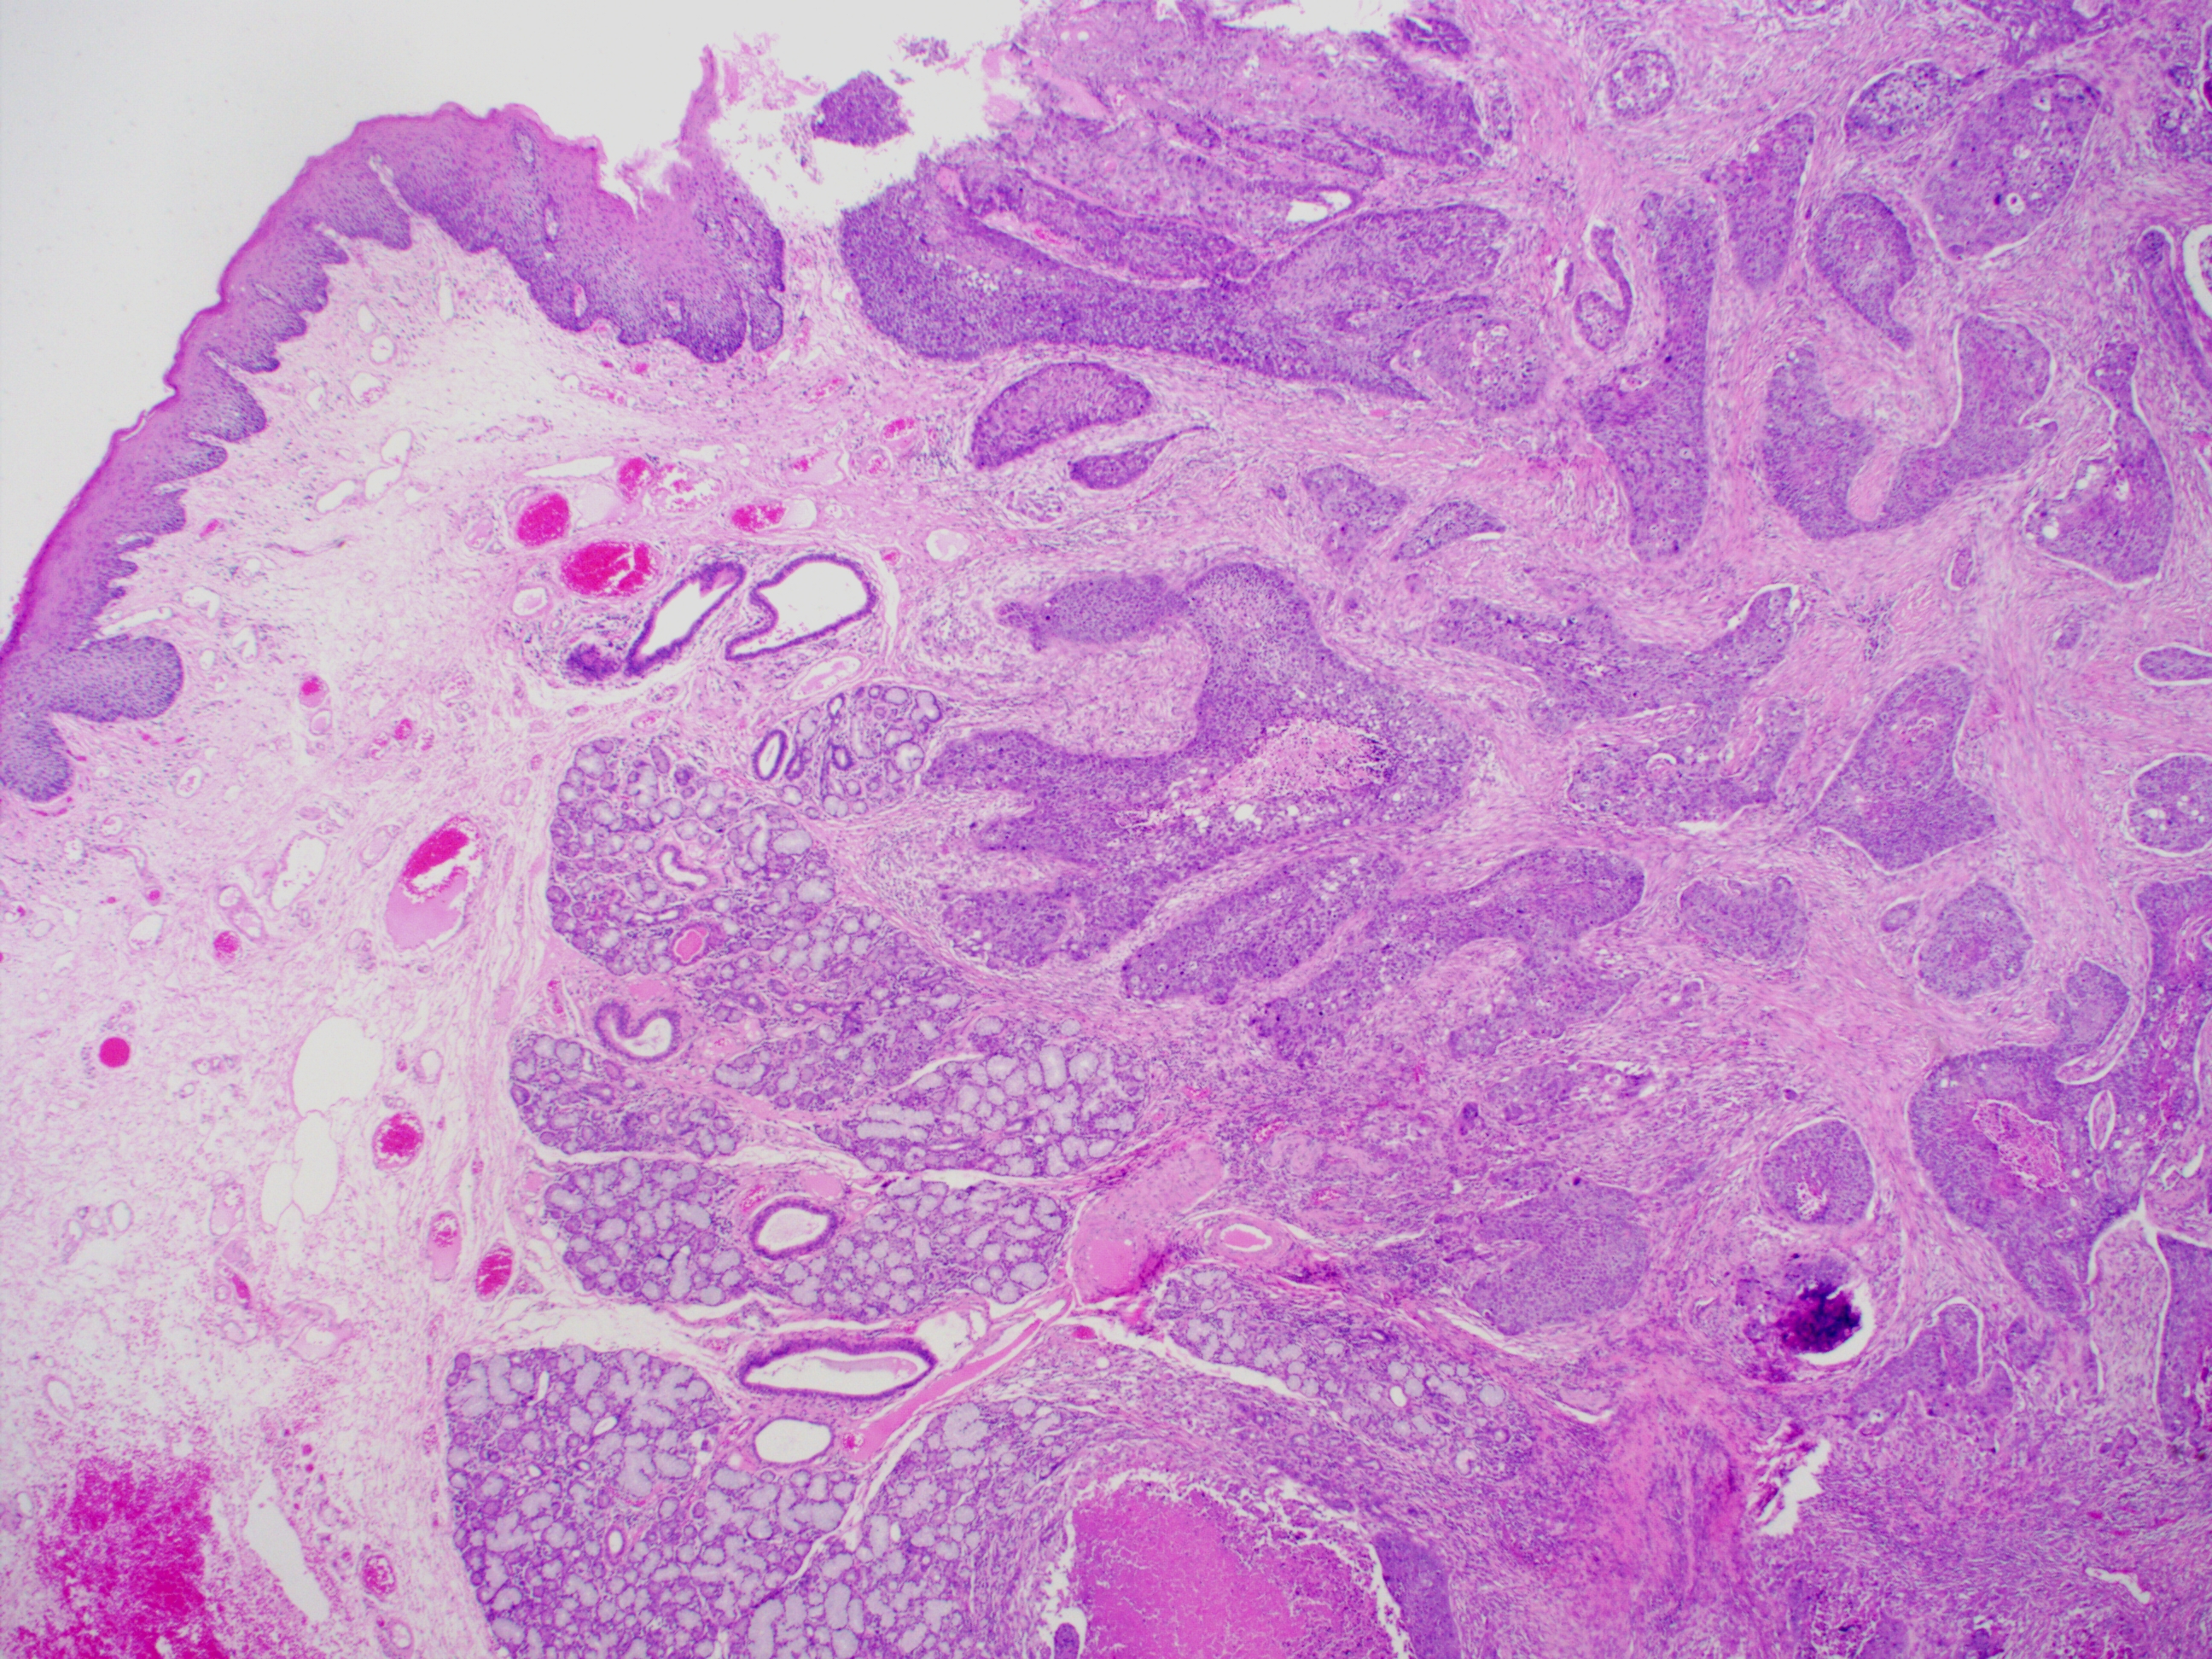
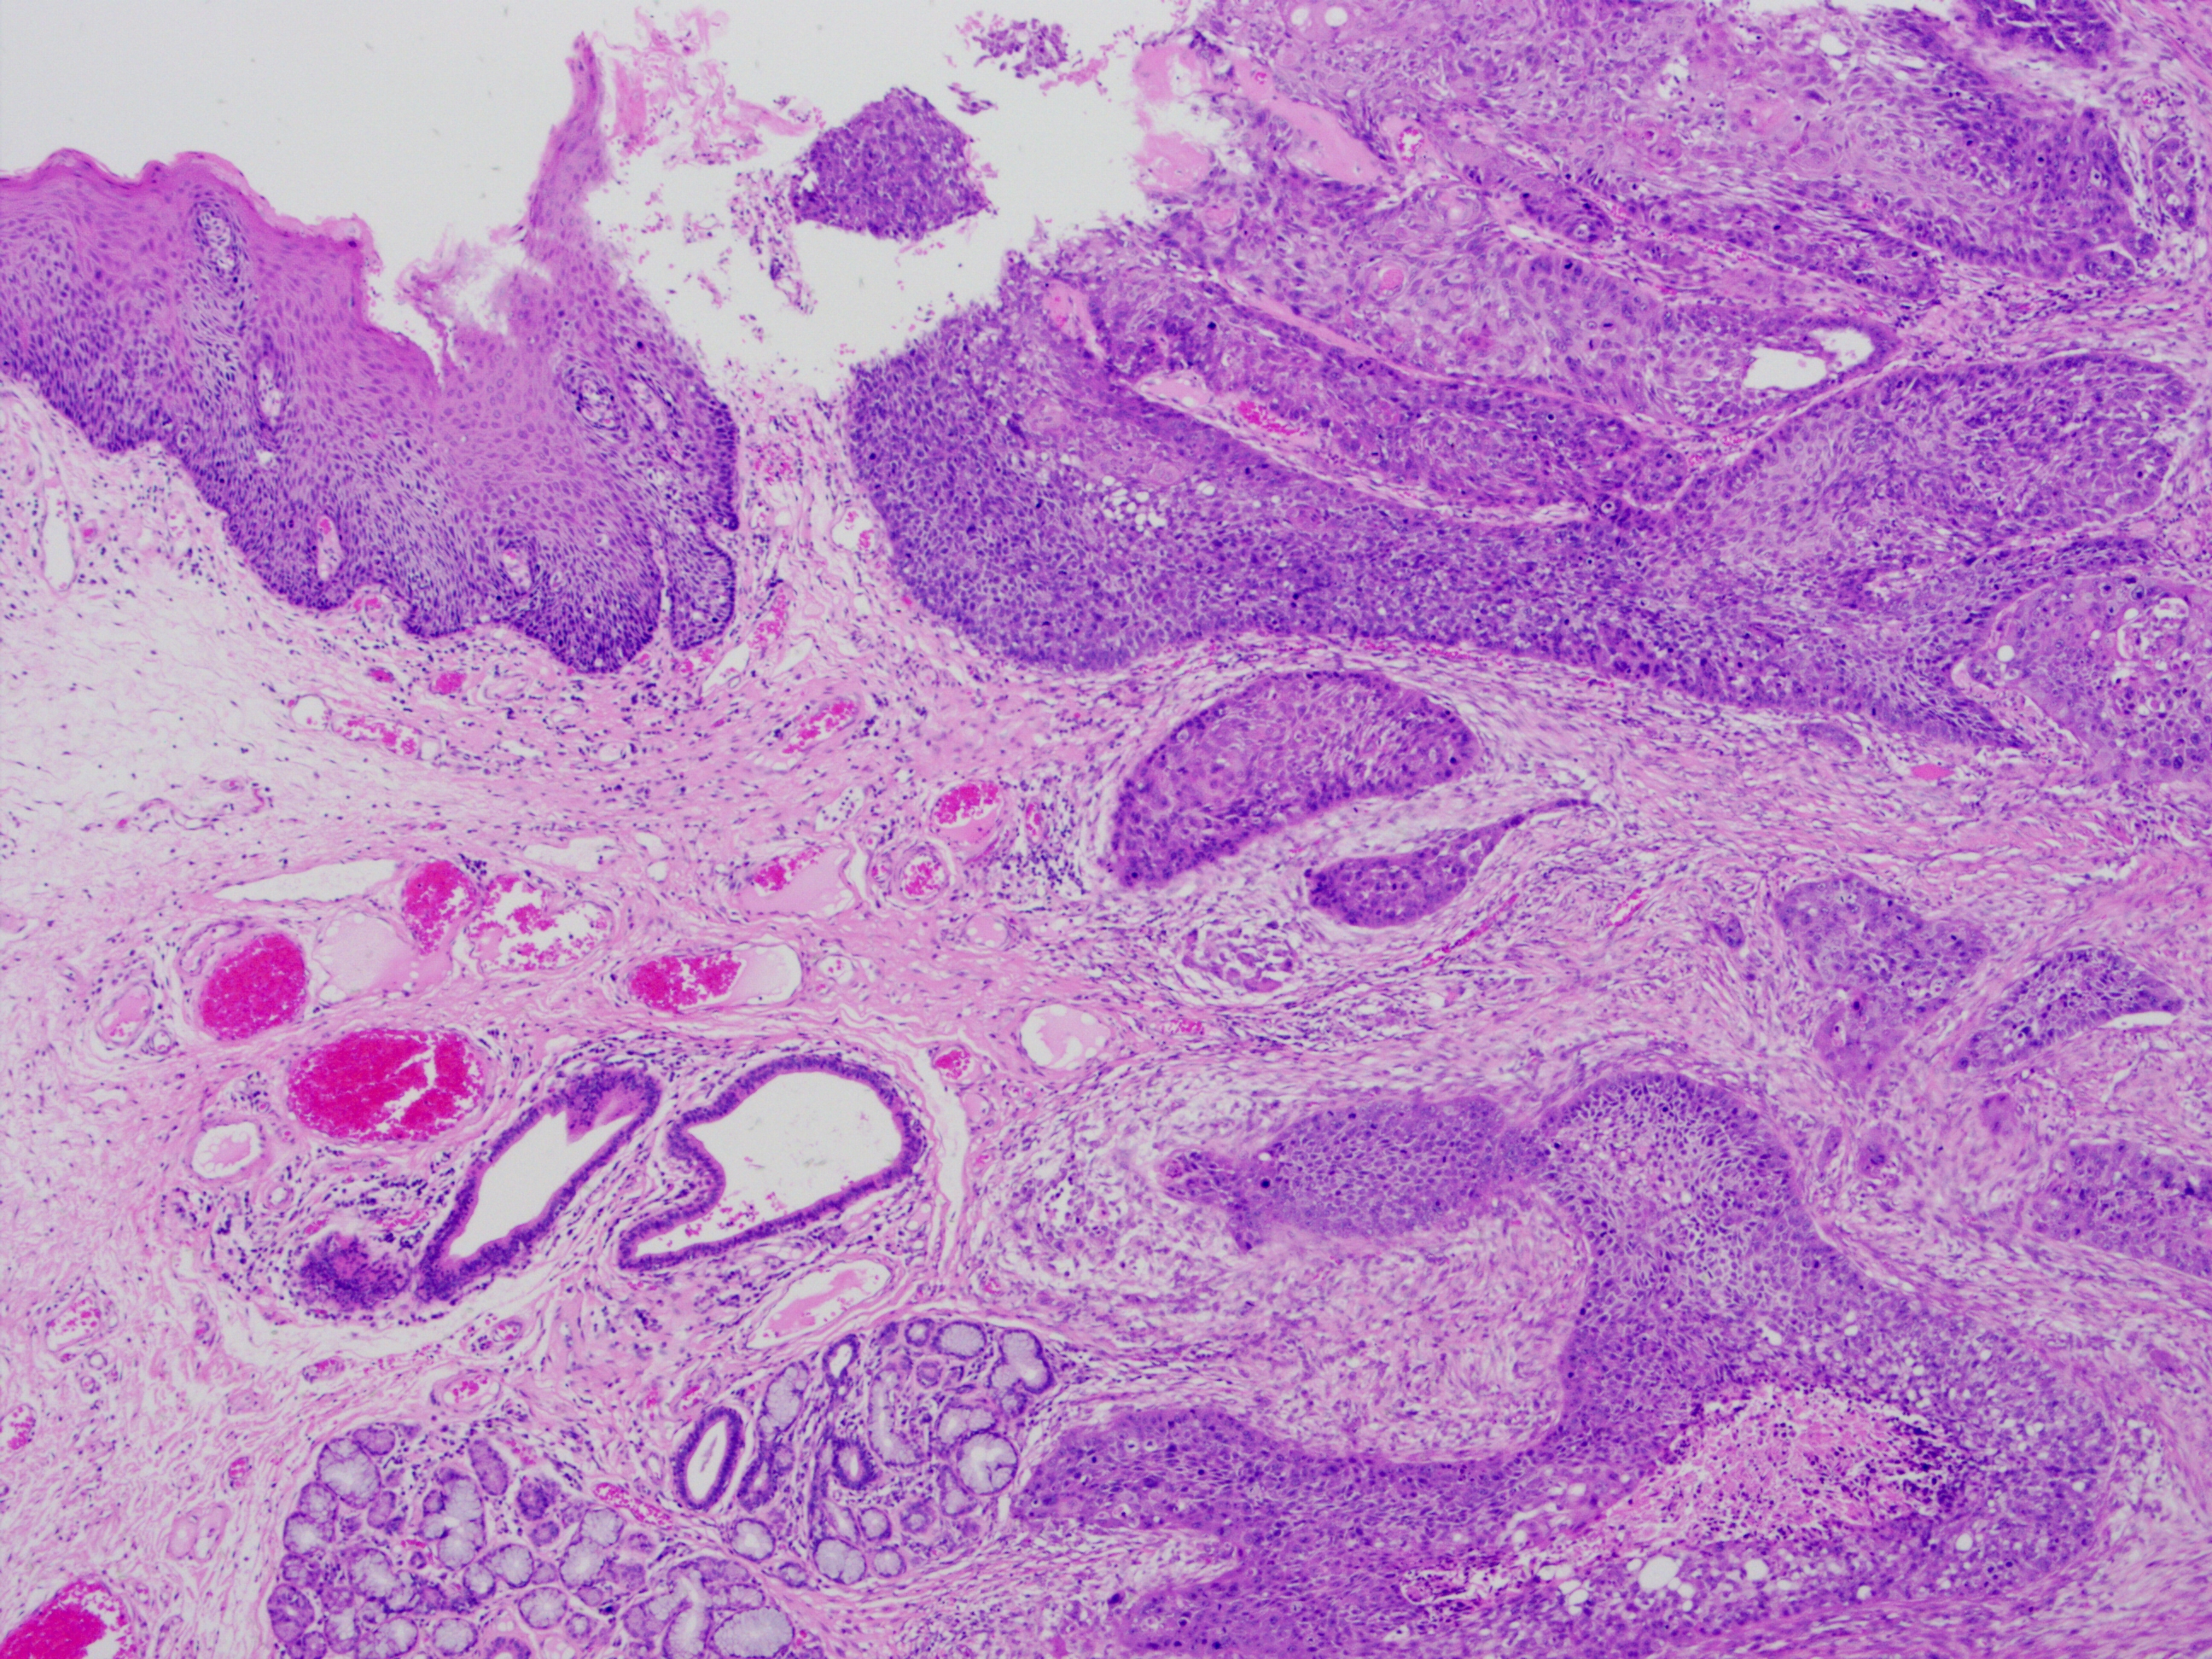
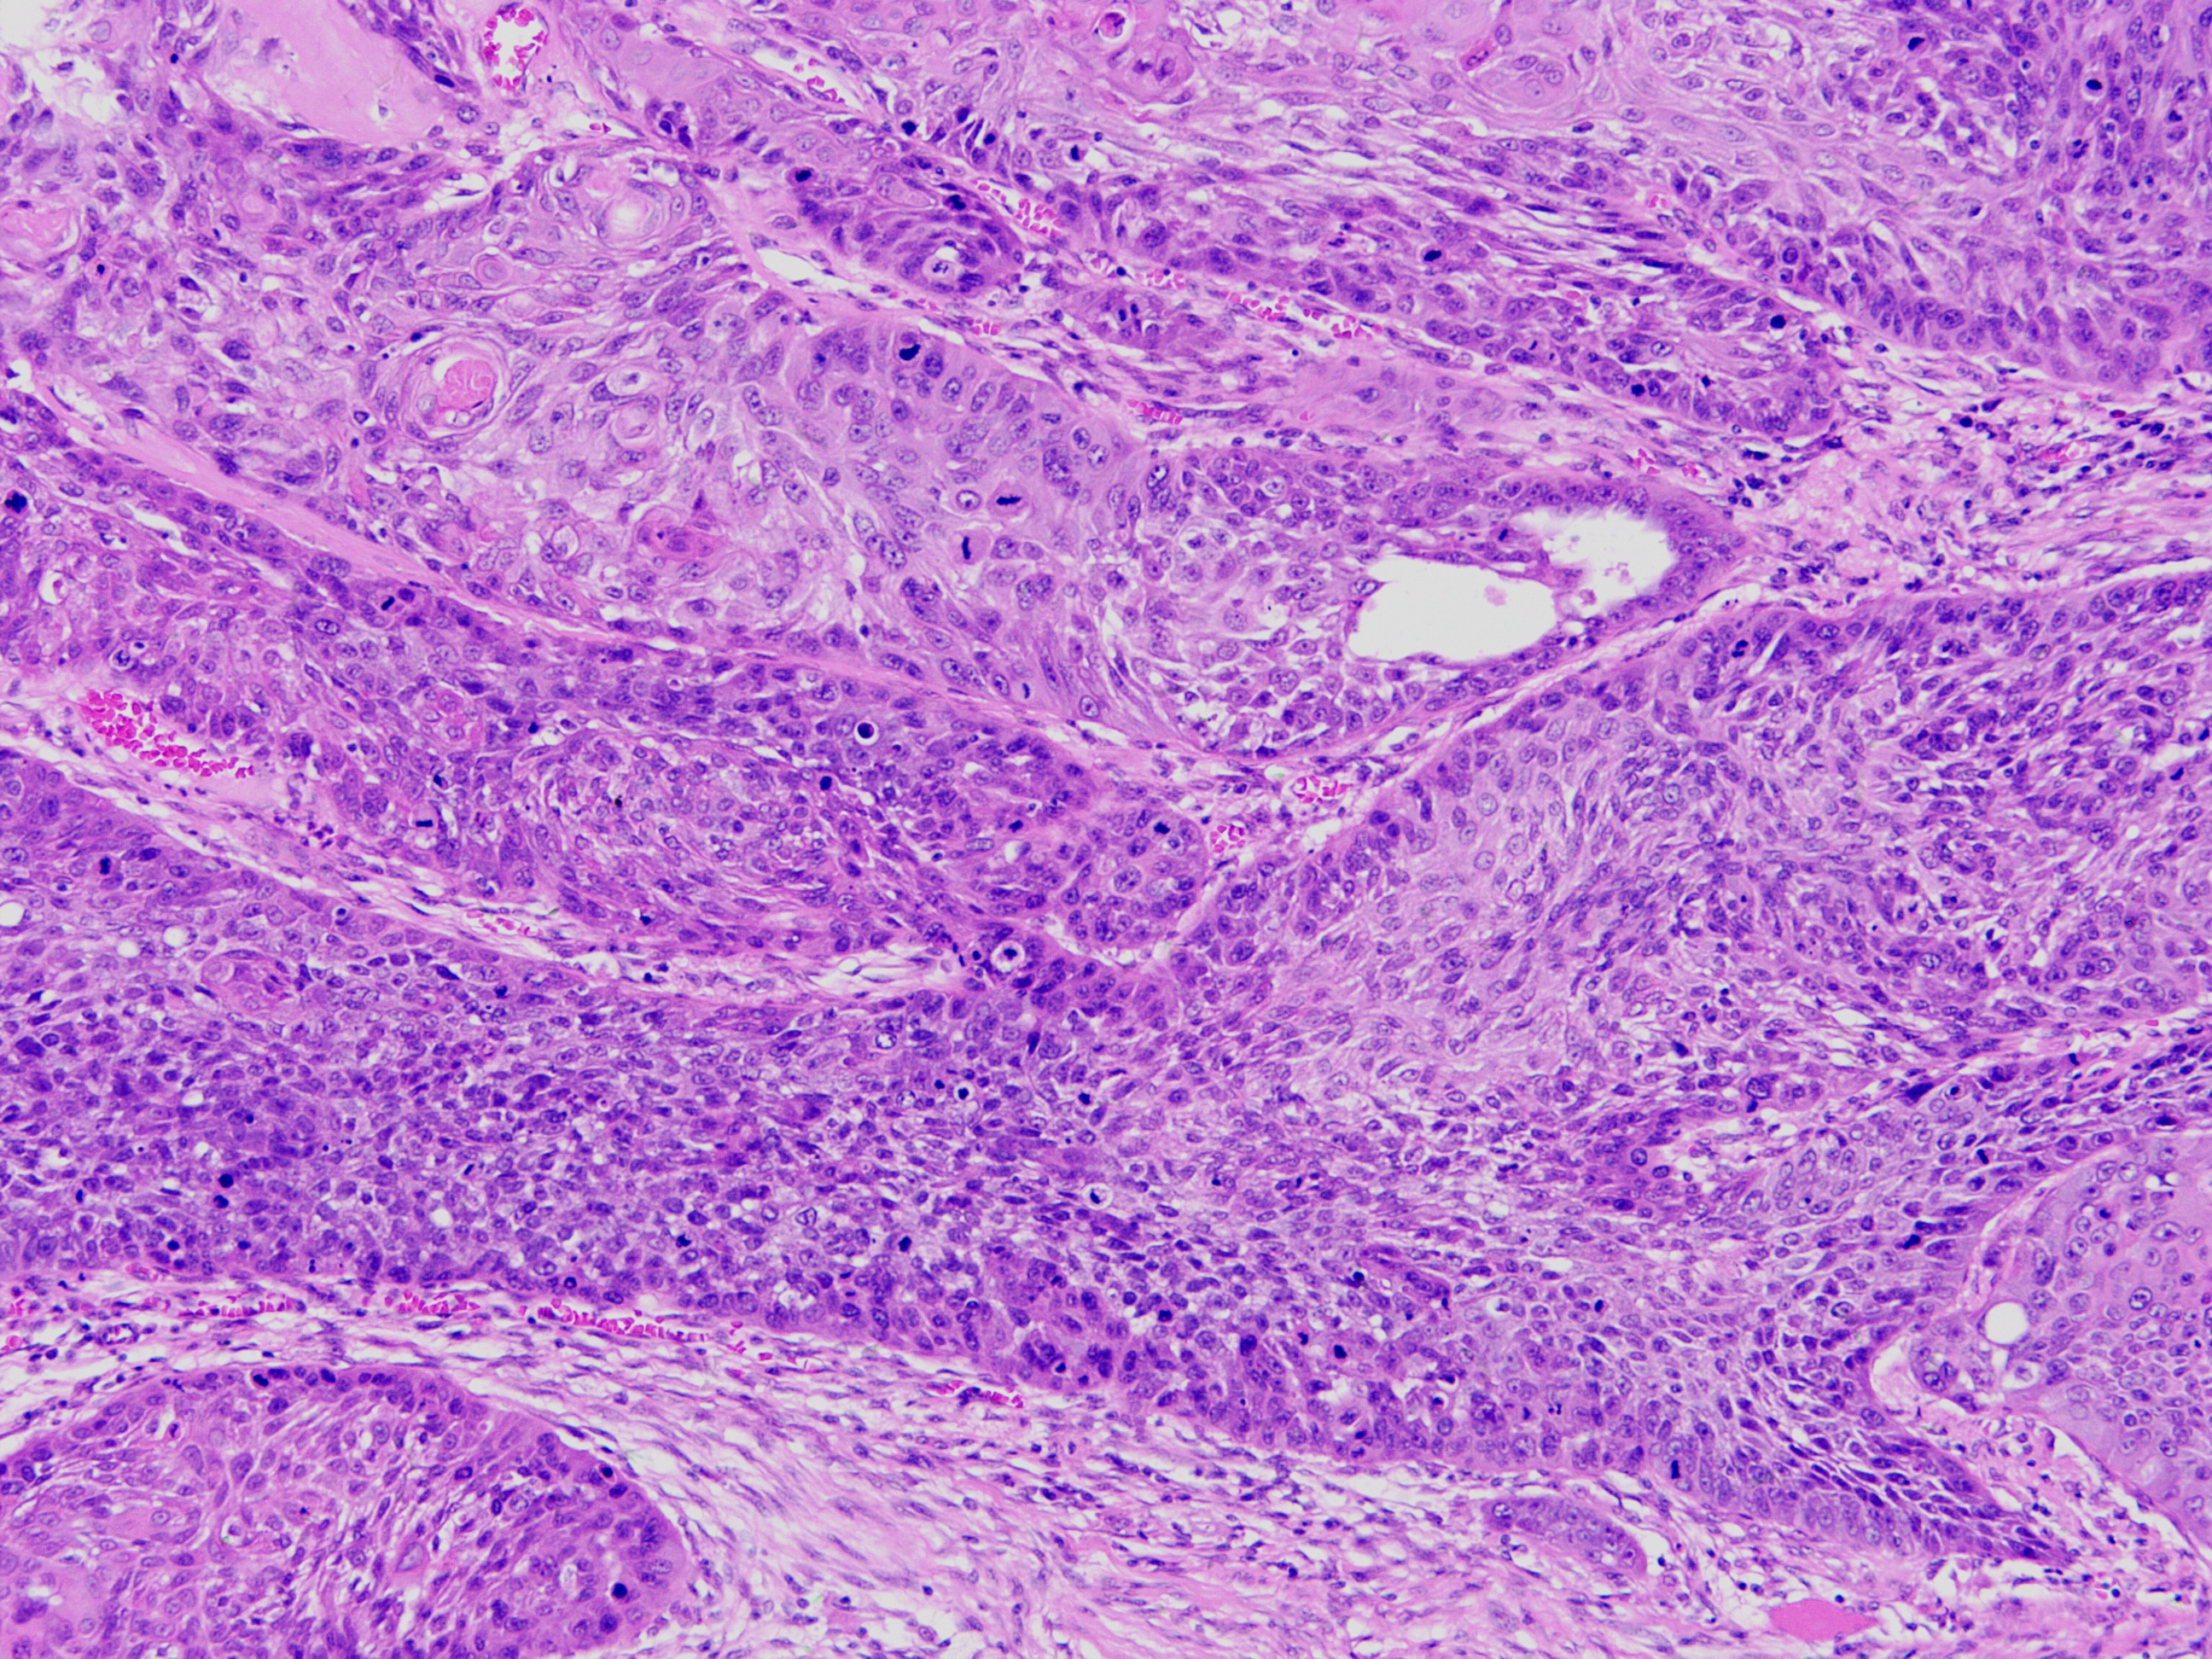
Formalin-fixed, paraffin-embedded tissue from the tongue, stained with H&E; three views of one area from the tumor at total magnifications of 20×, 40× and 100×, in that order.
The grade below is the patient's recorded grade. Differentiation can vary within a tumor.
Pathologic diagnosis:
Squamous cell carcinoma (SCC), well differentiated.